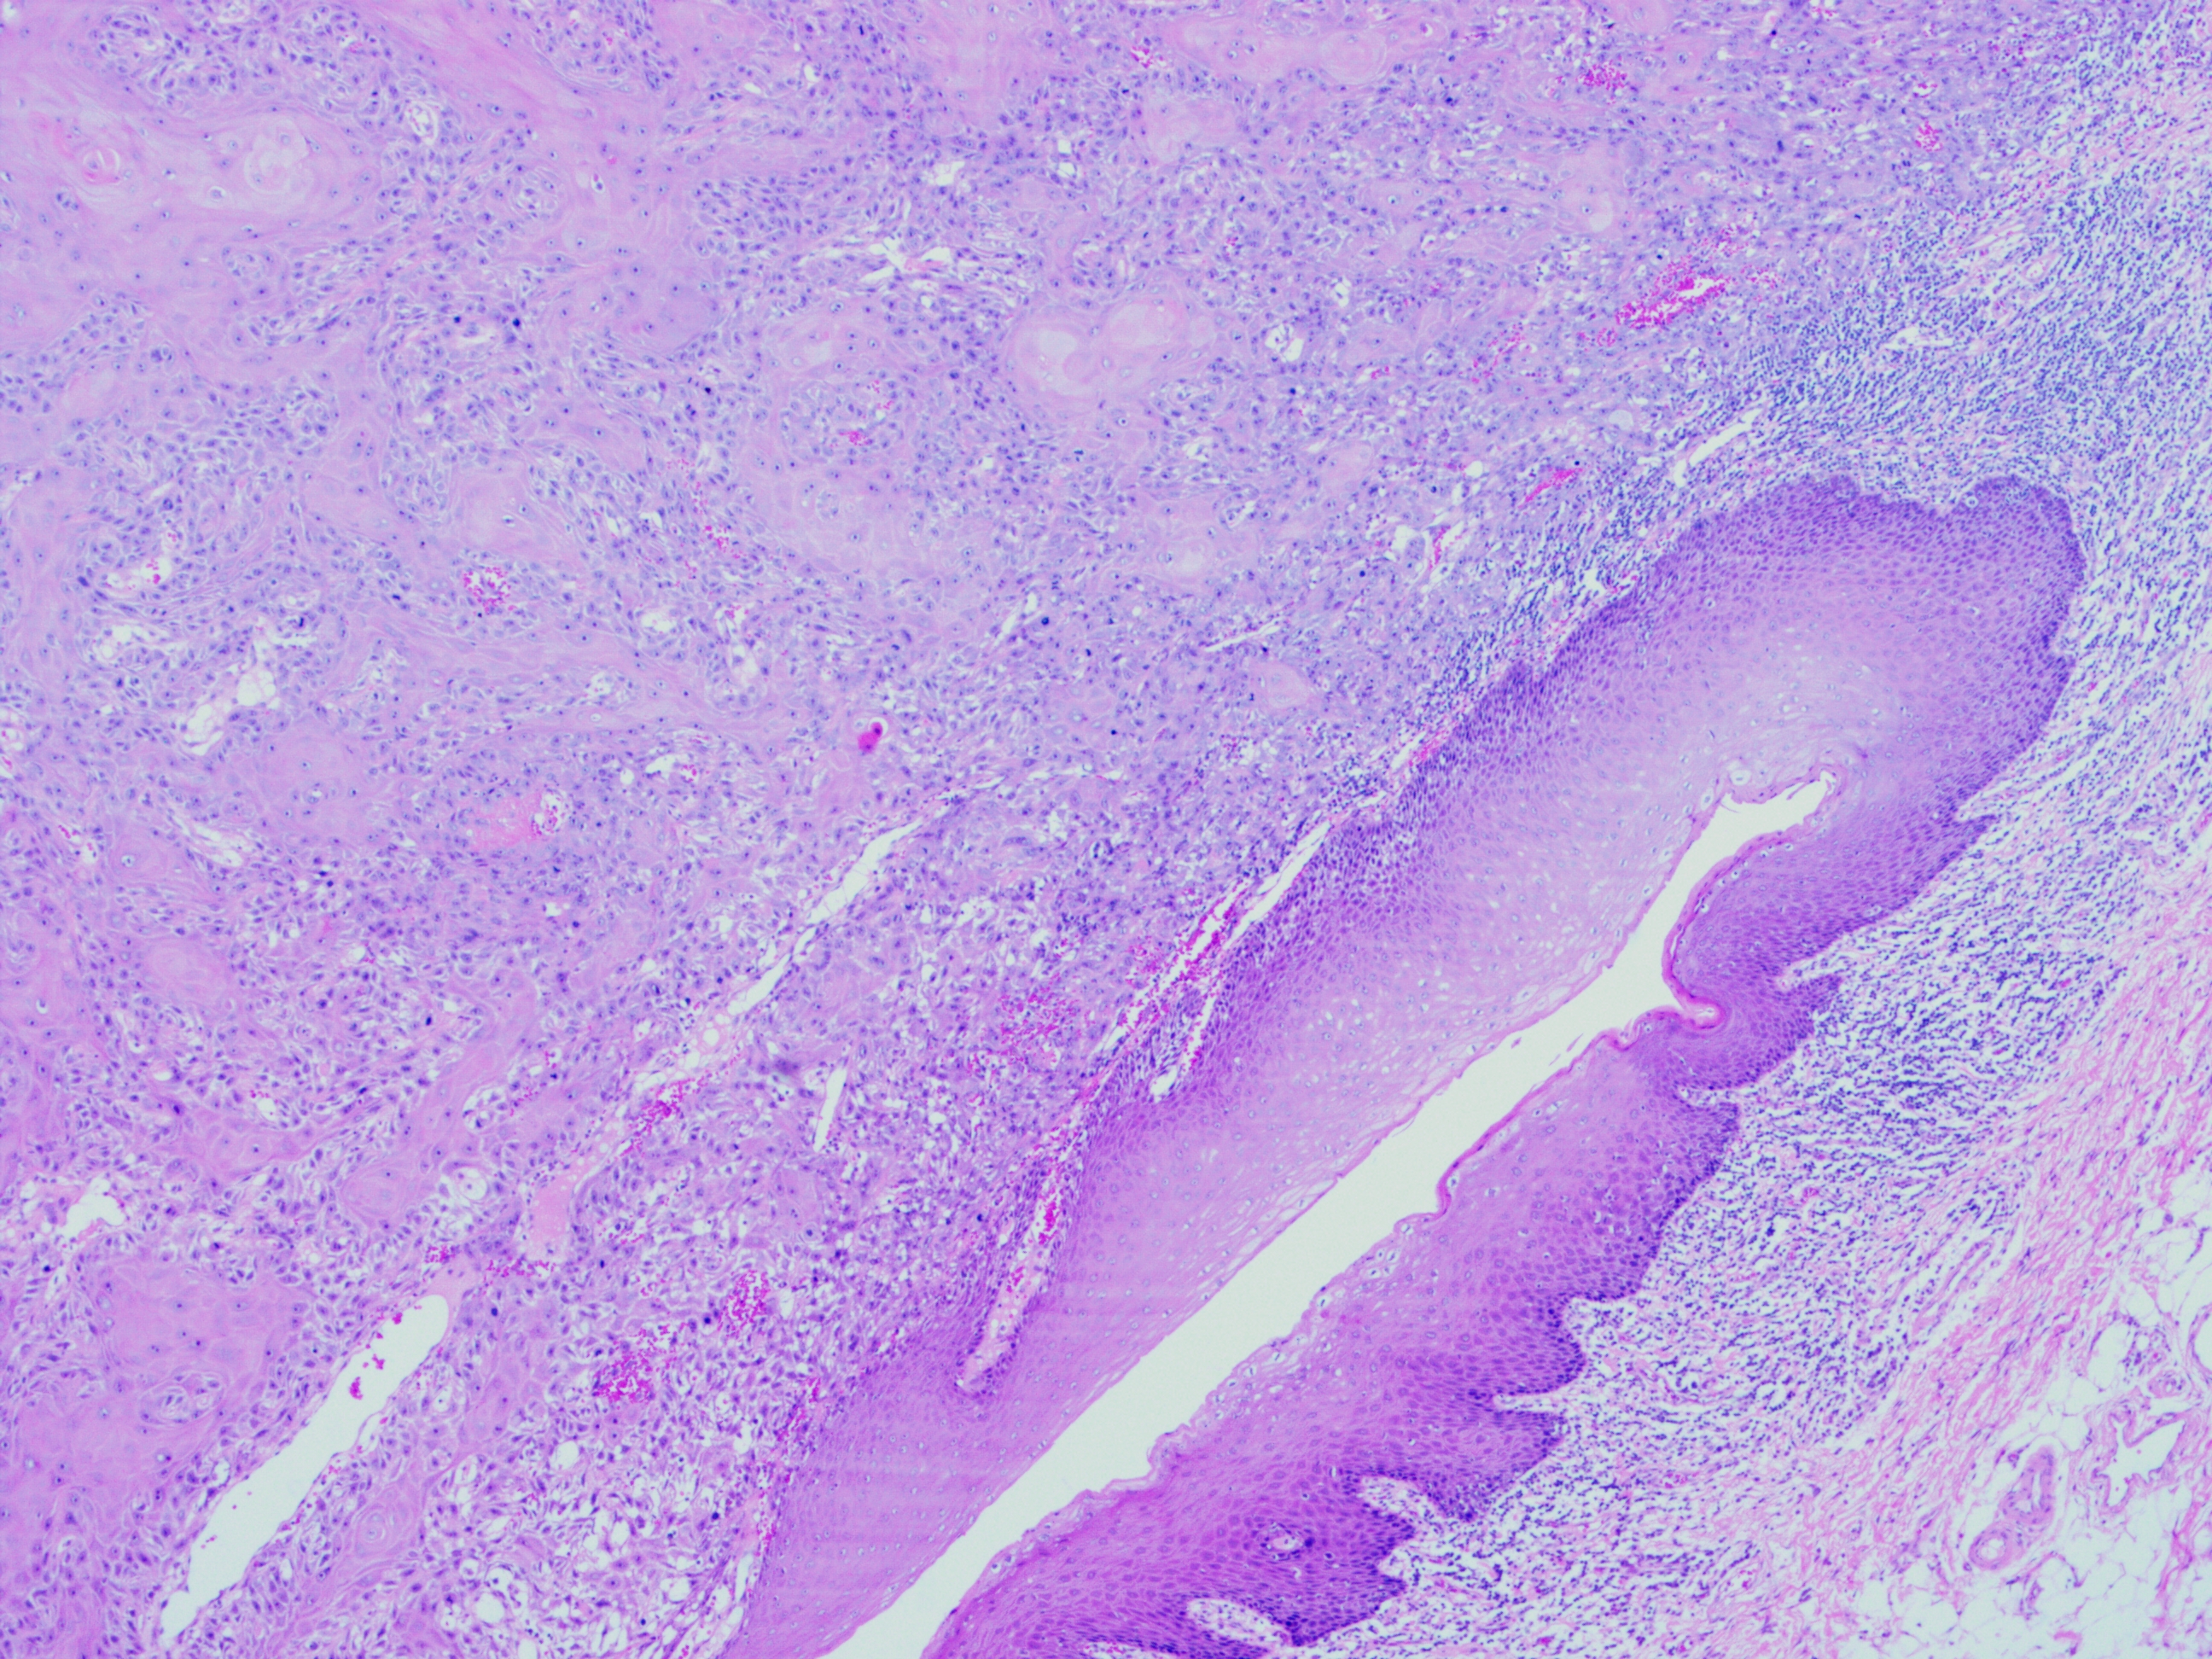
Above: ×40.
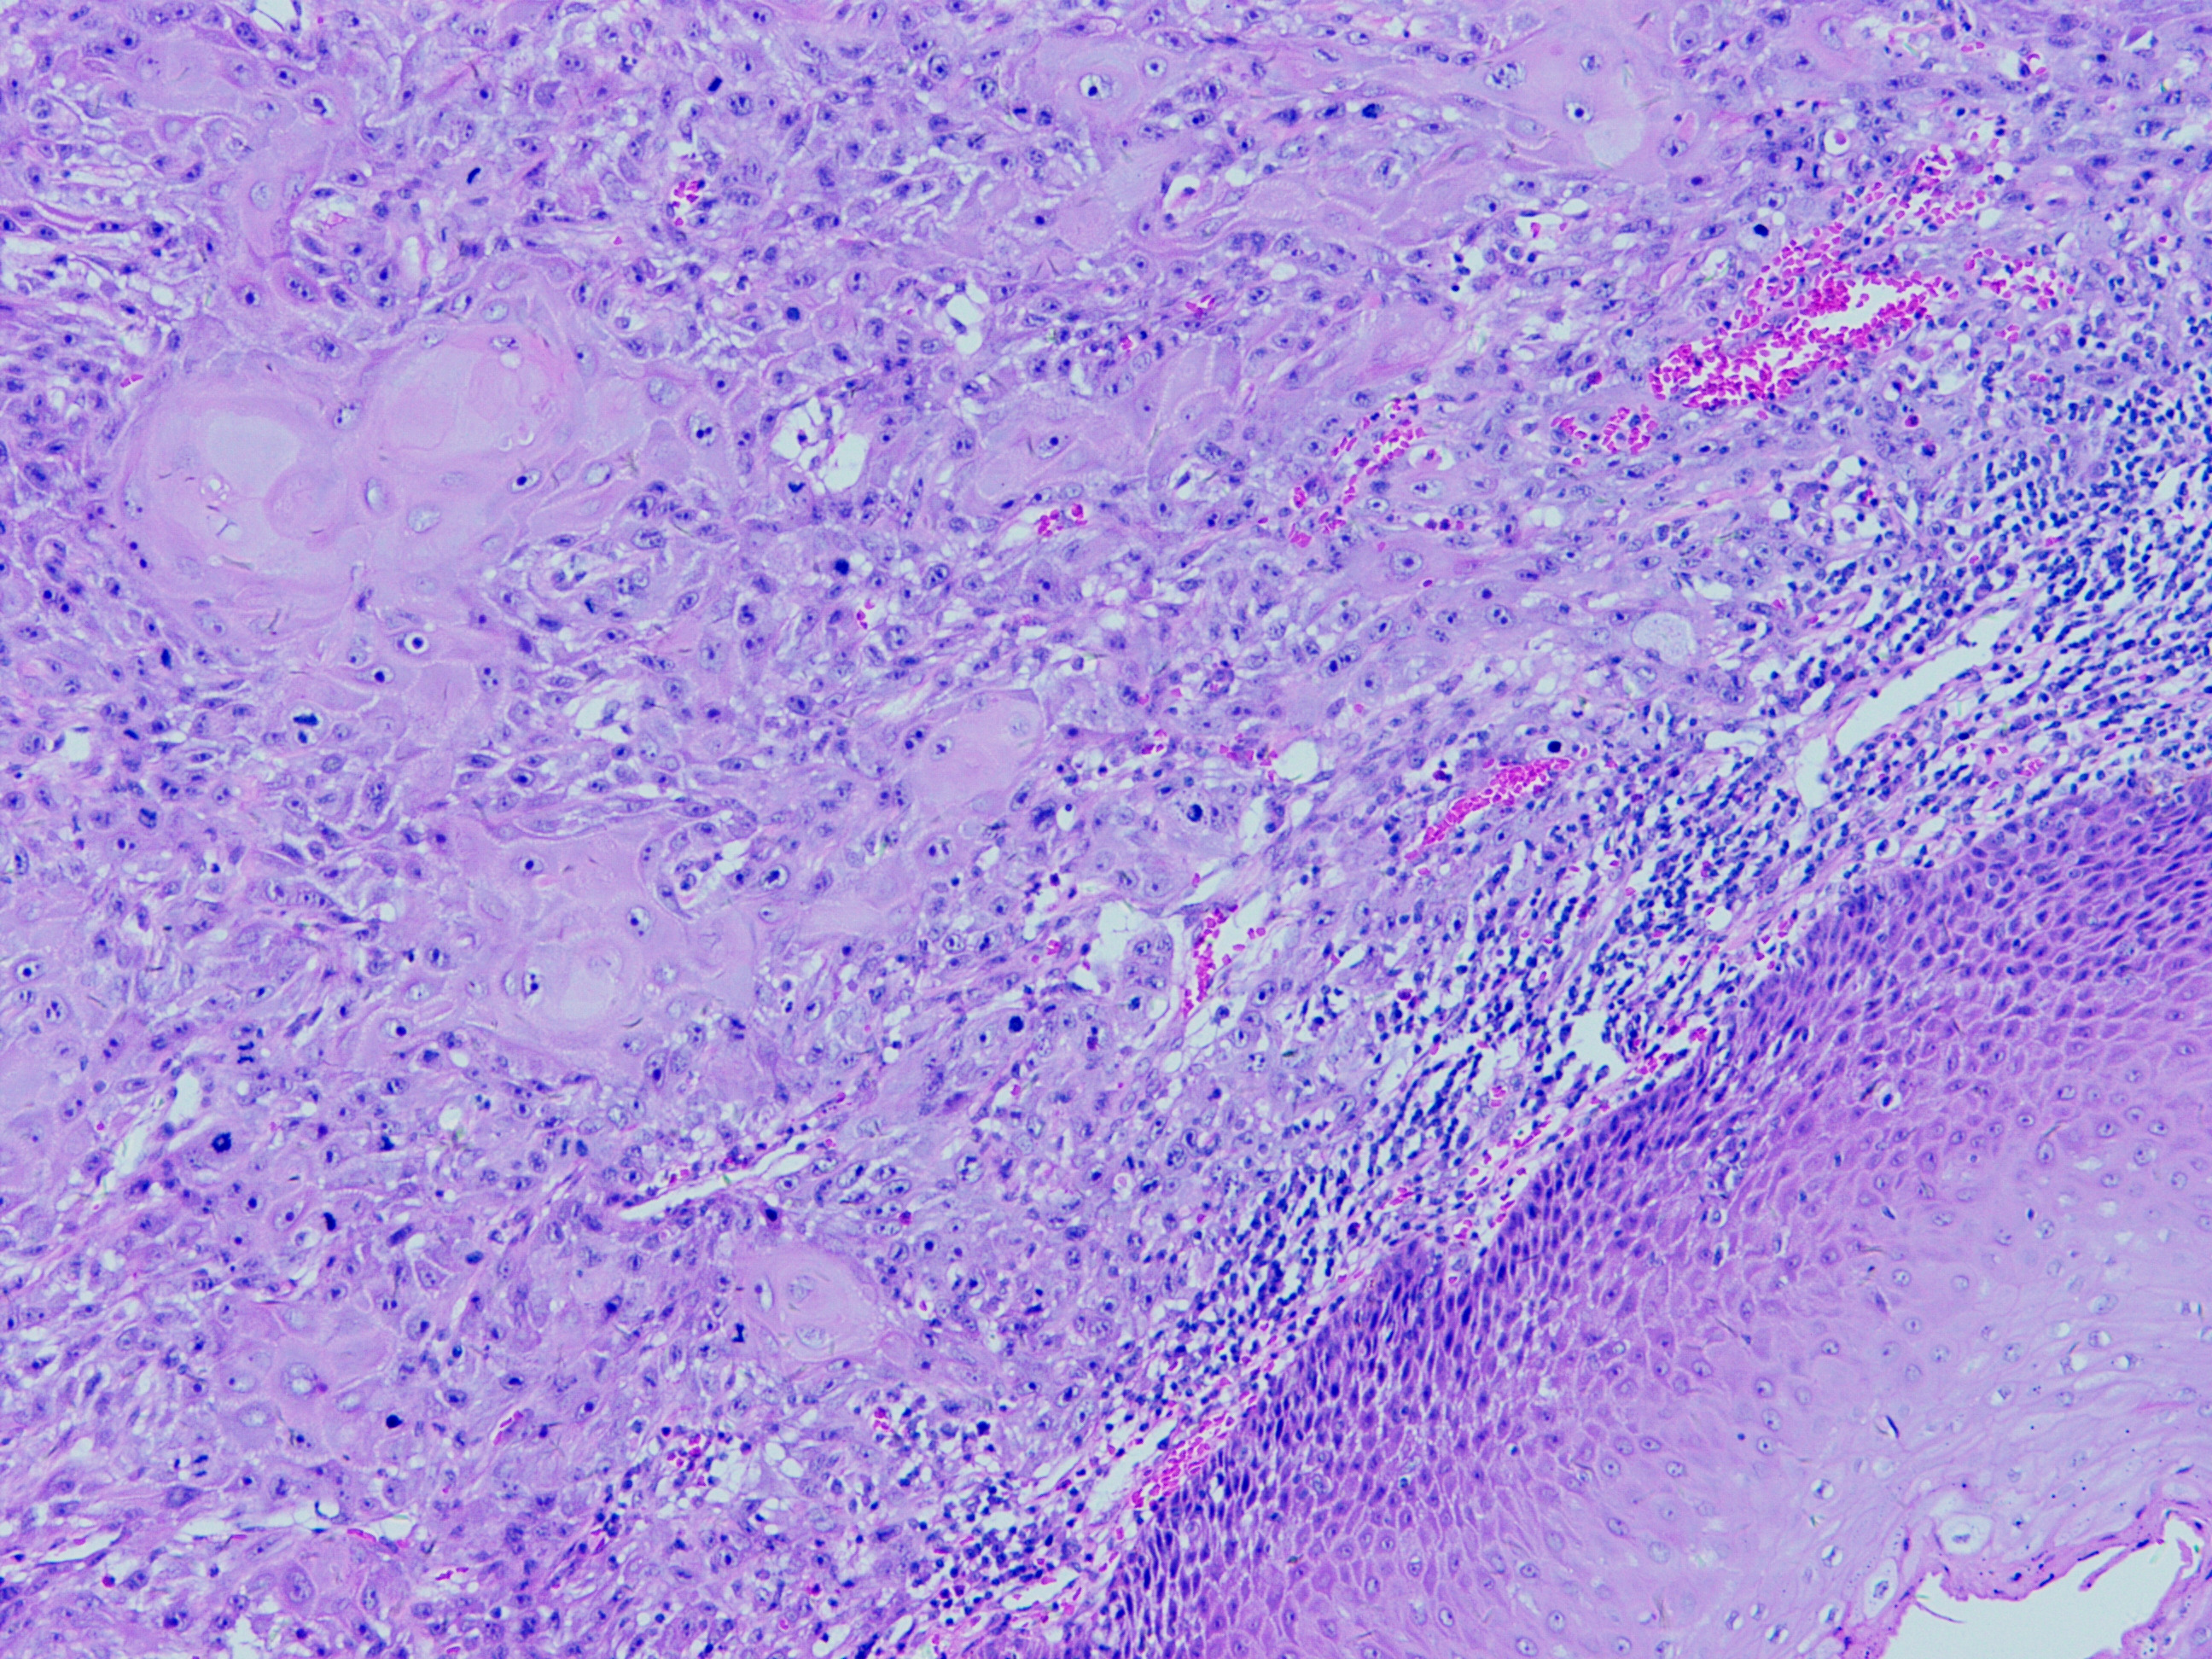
Above: ×100.
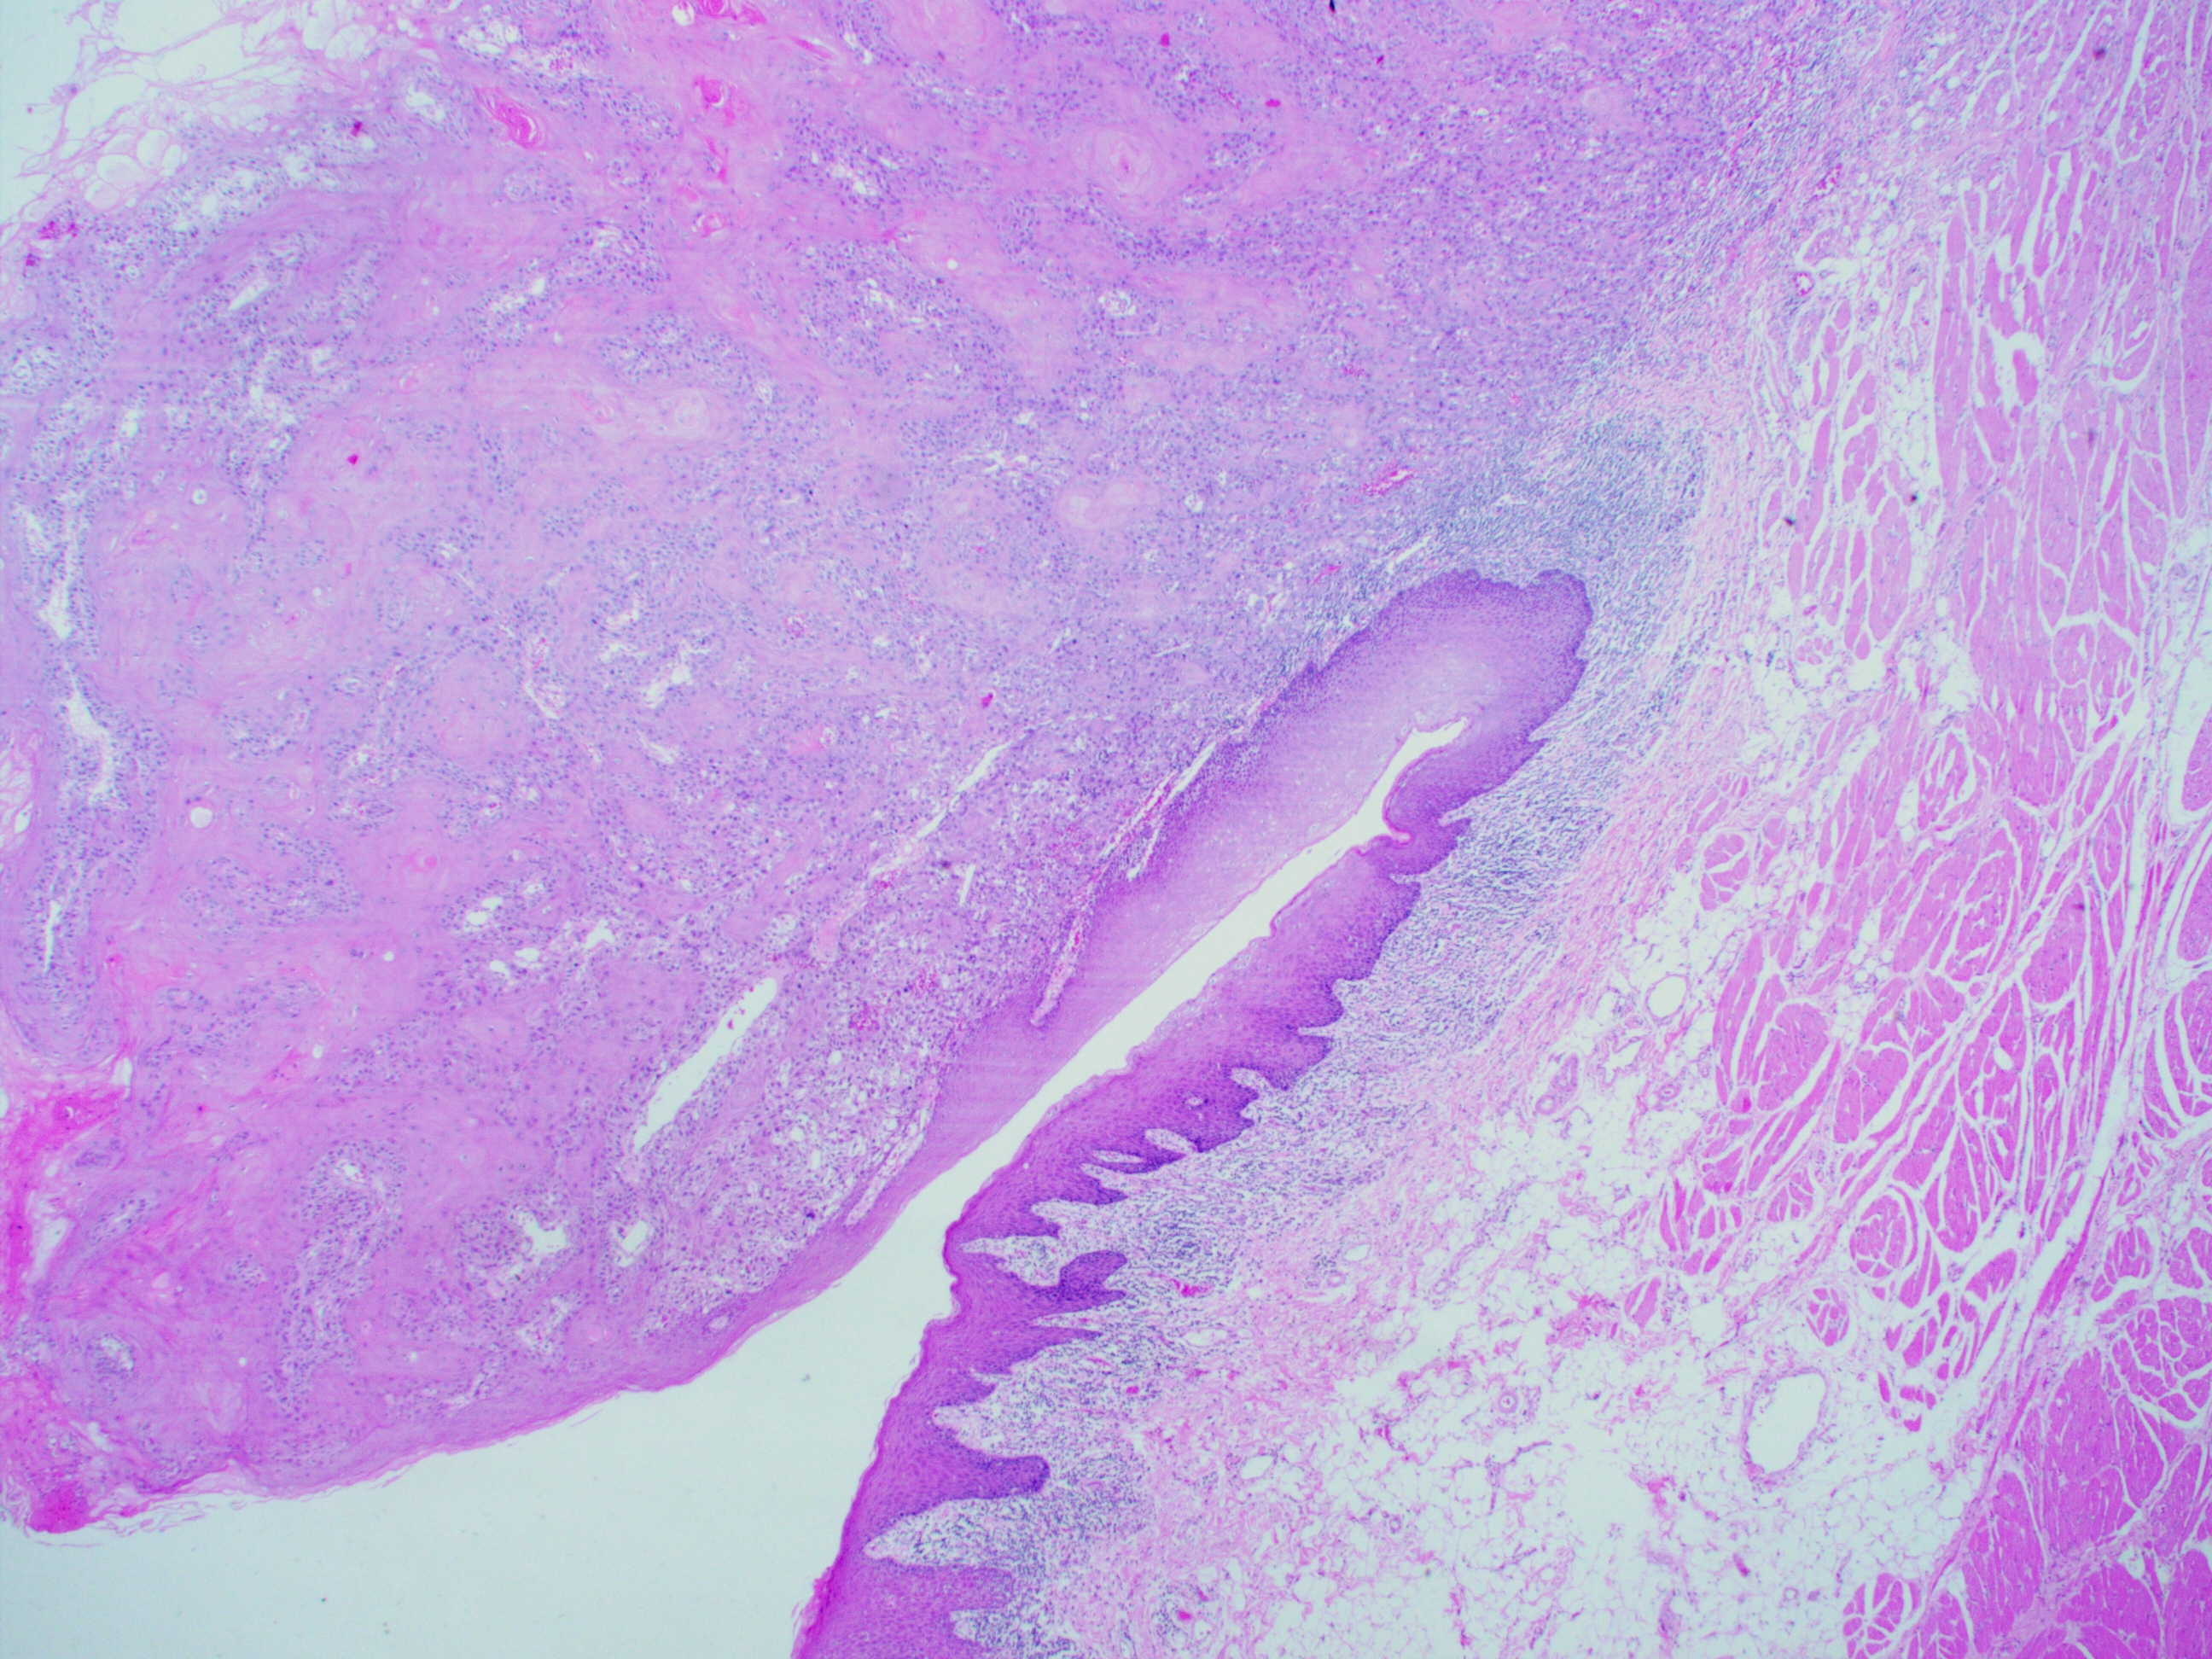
Above: ×20.
Three microscope photos: a lesion removed from the gingiva or jaw, stained with H&E, showing the lesion.
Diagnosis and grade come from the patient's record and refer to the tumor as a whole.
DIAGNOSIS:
Moderately differentiated squamous cell carcinoma of the gingiva or jaw.